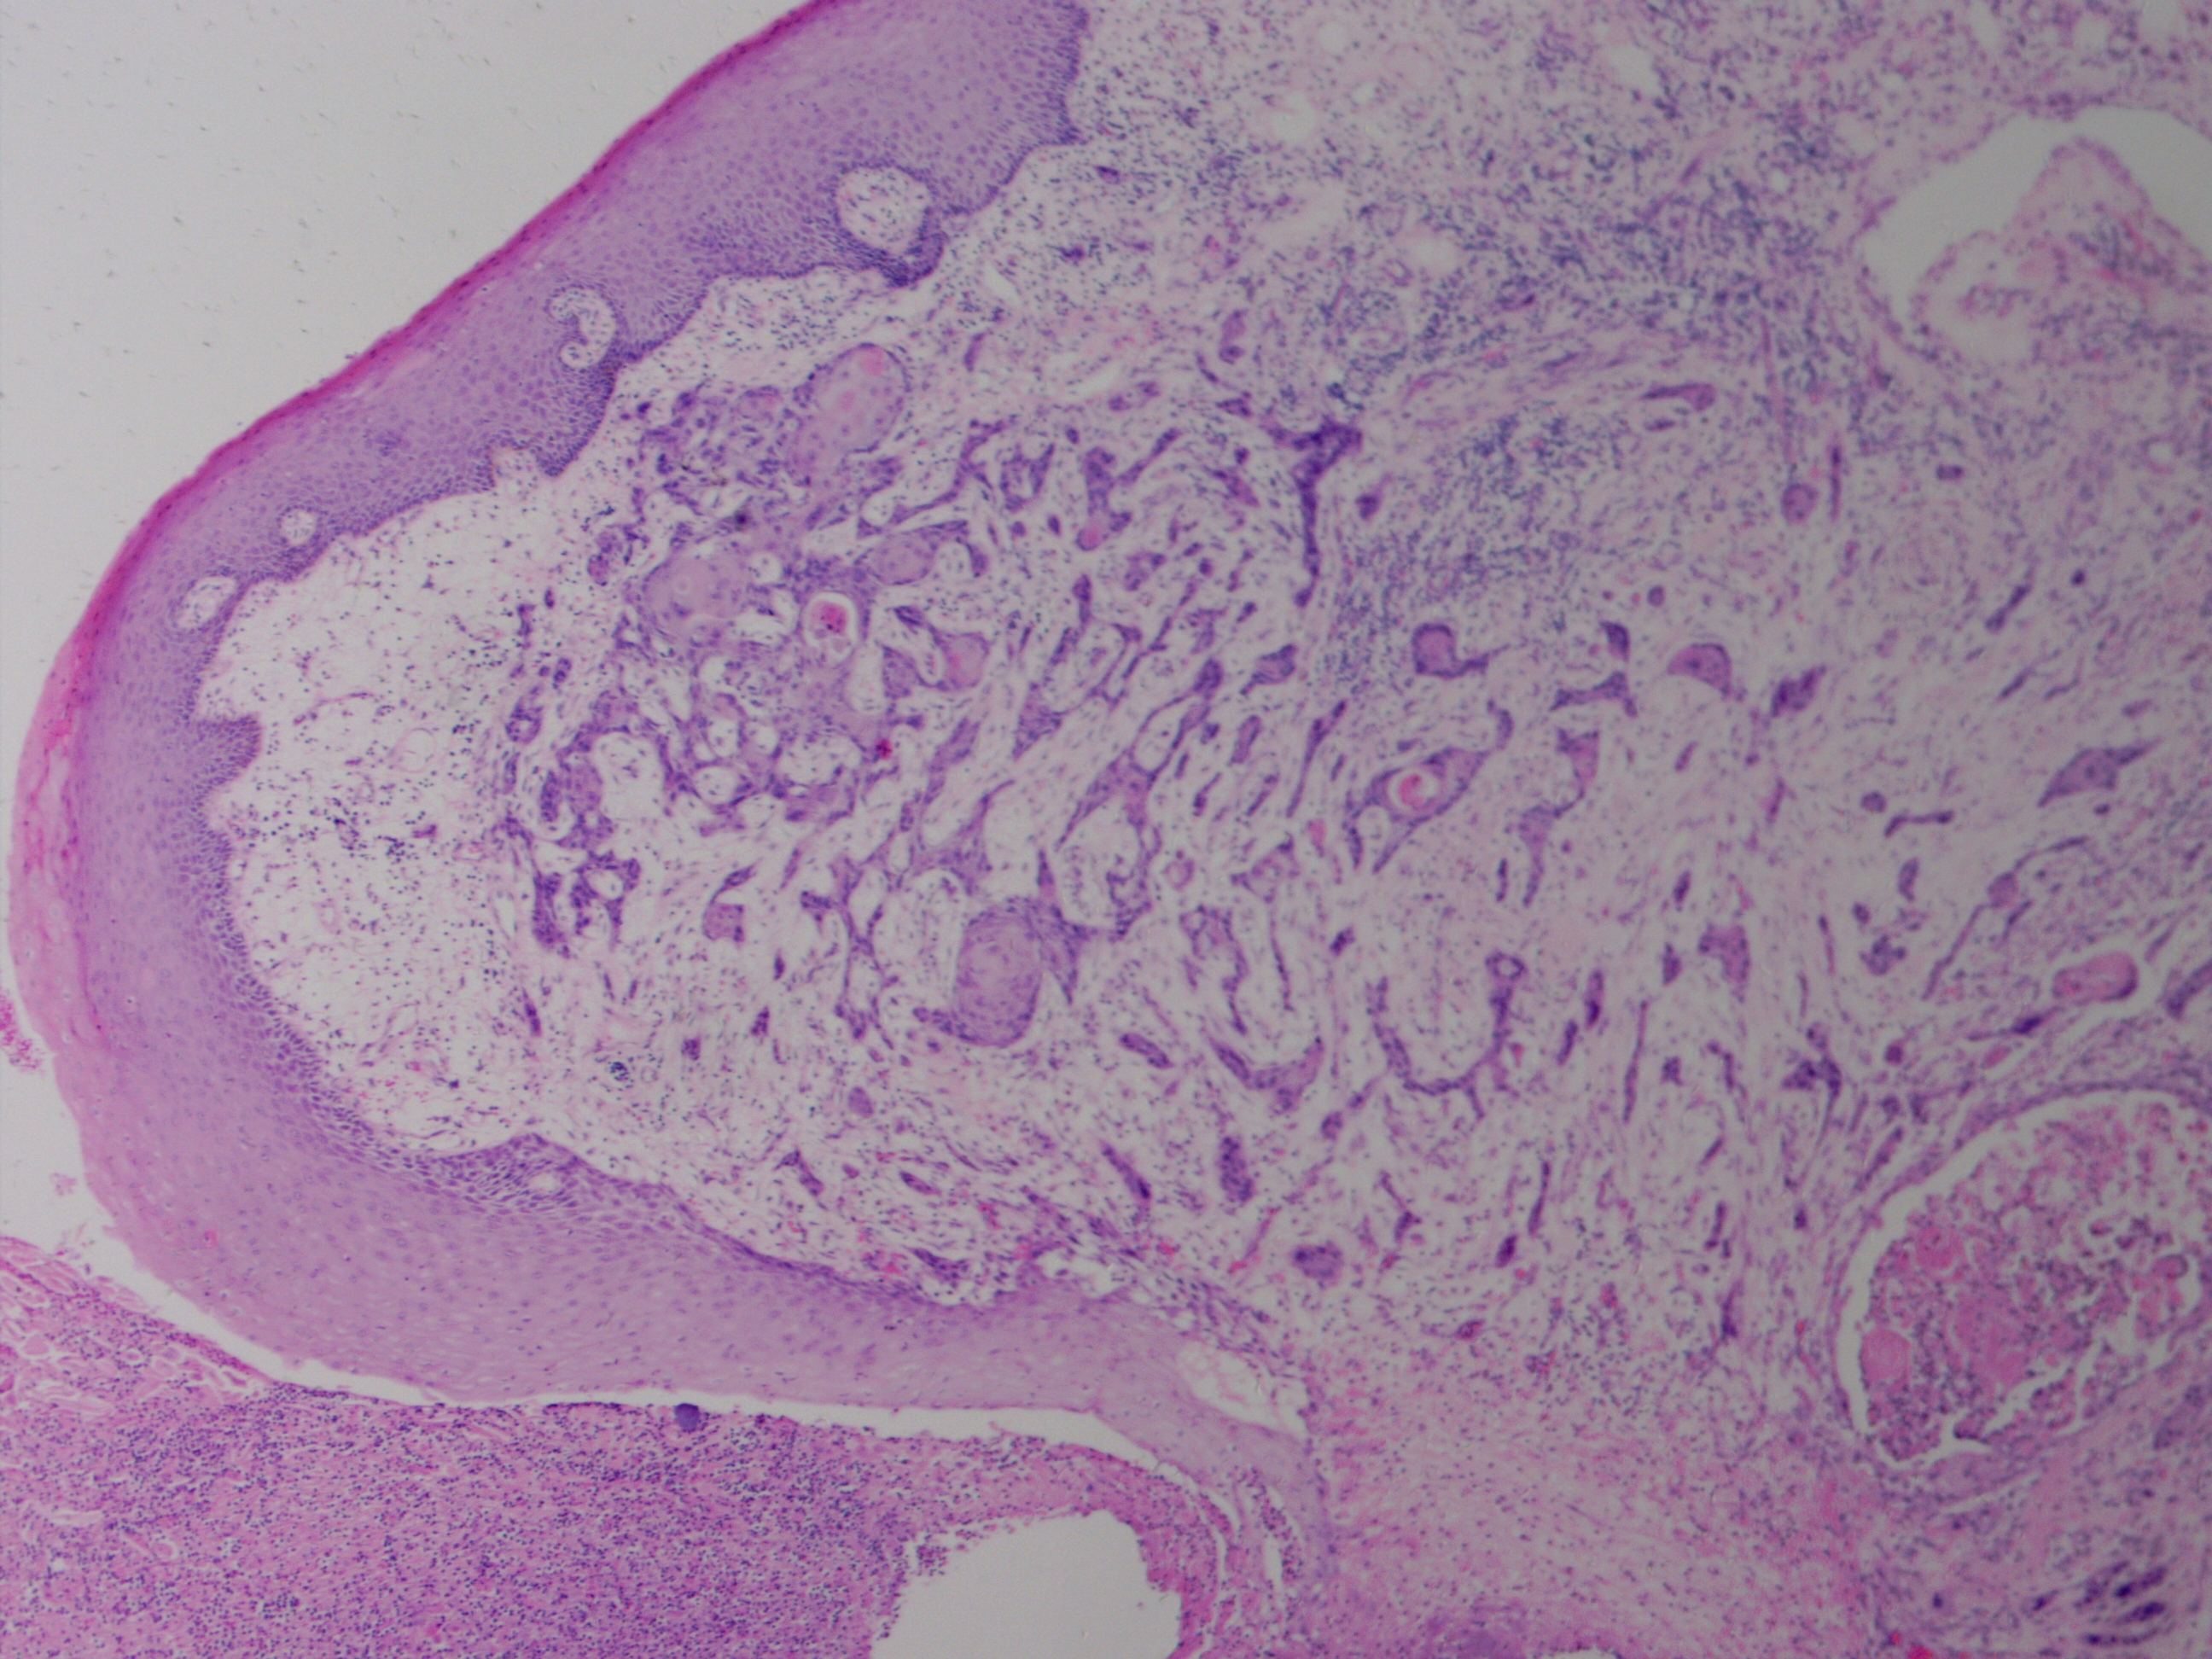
Image 1: H&E stain, total magnification 40×.
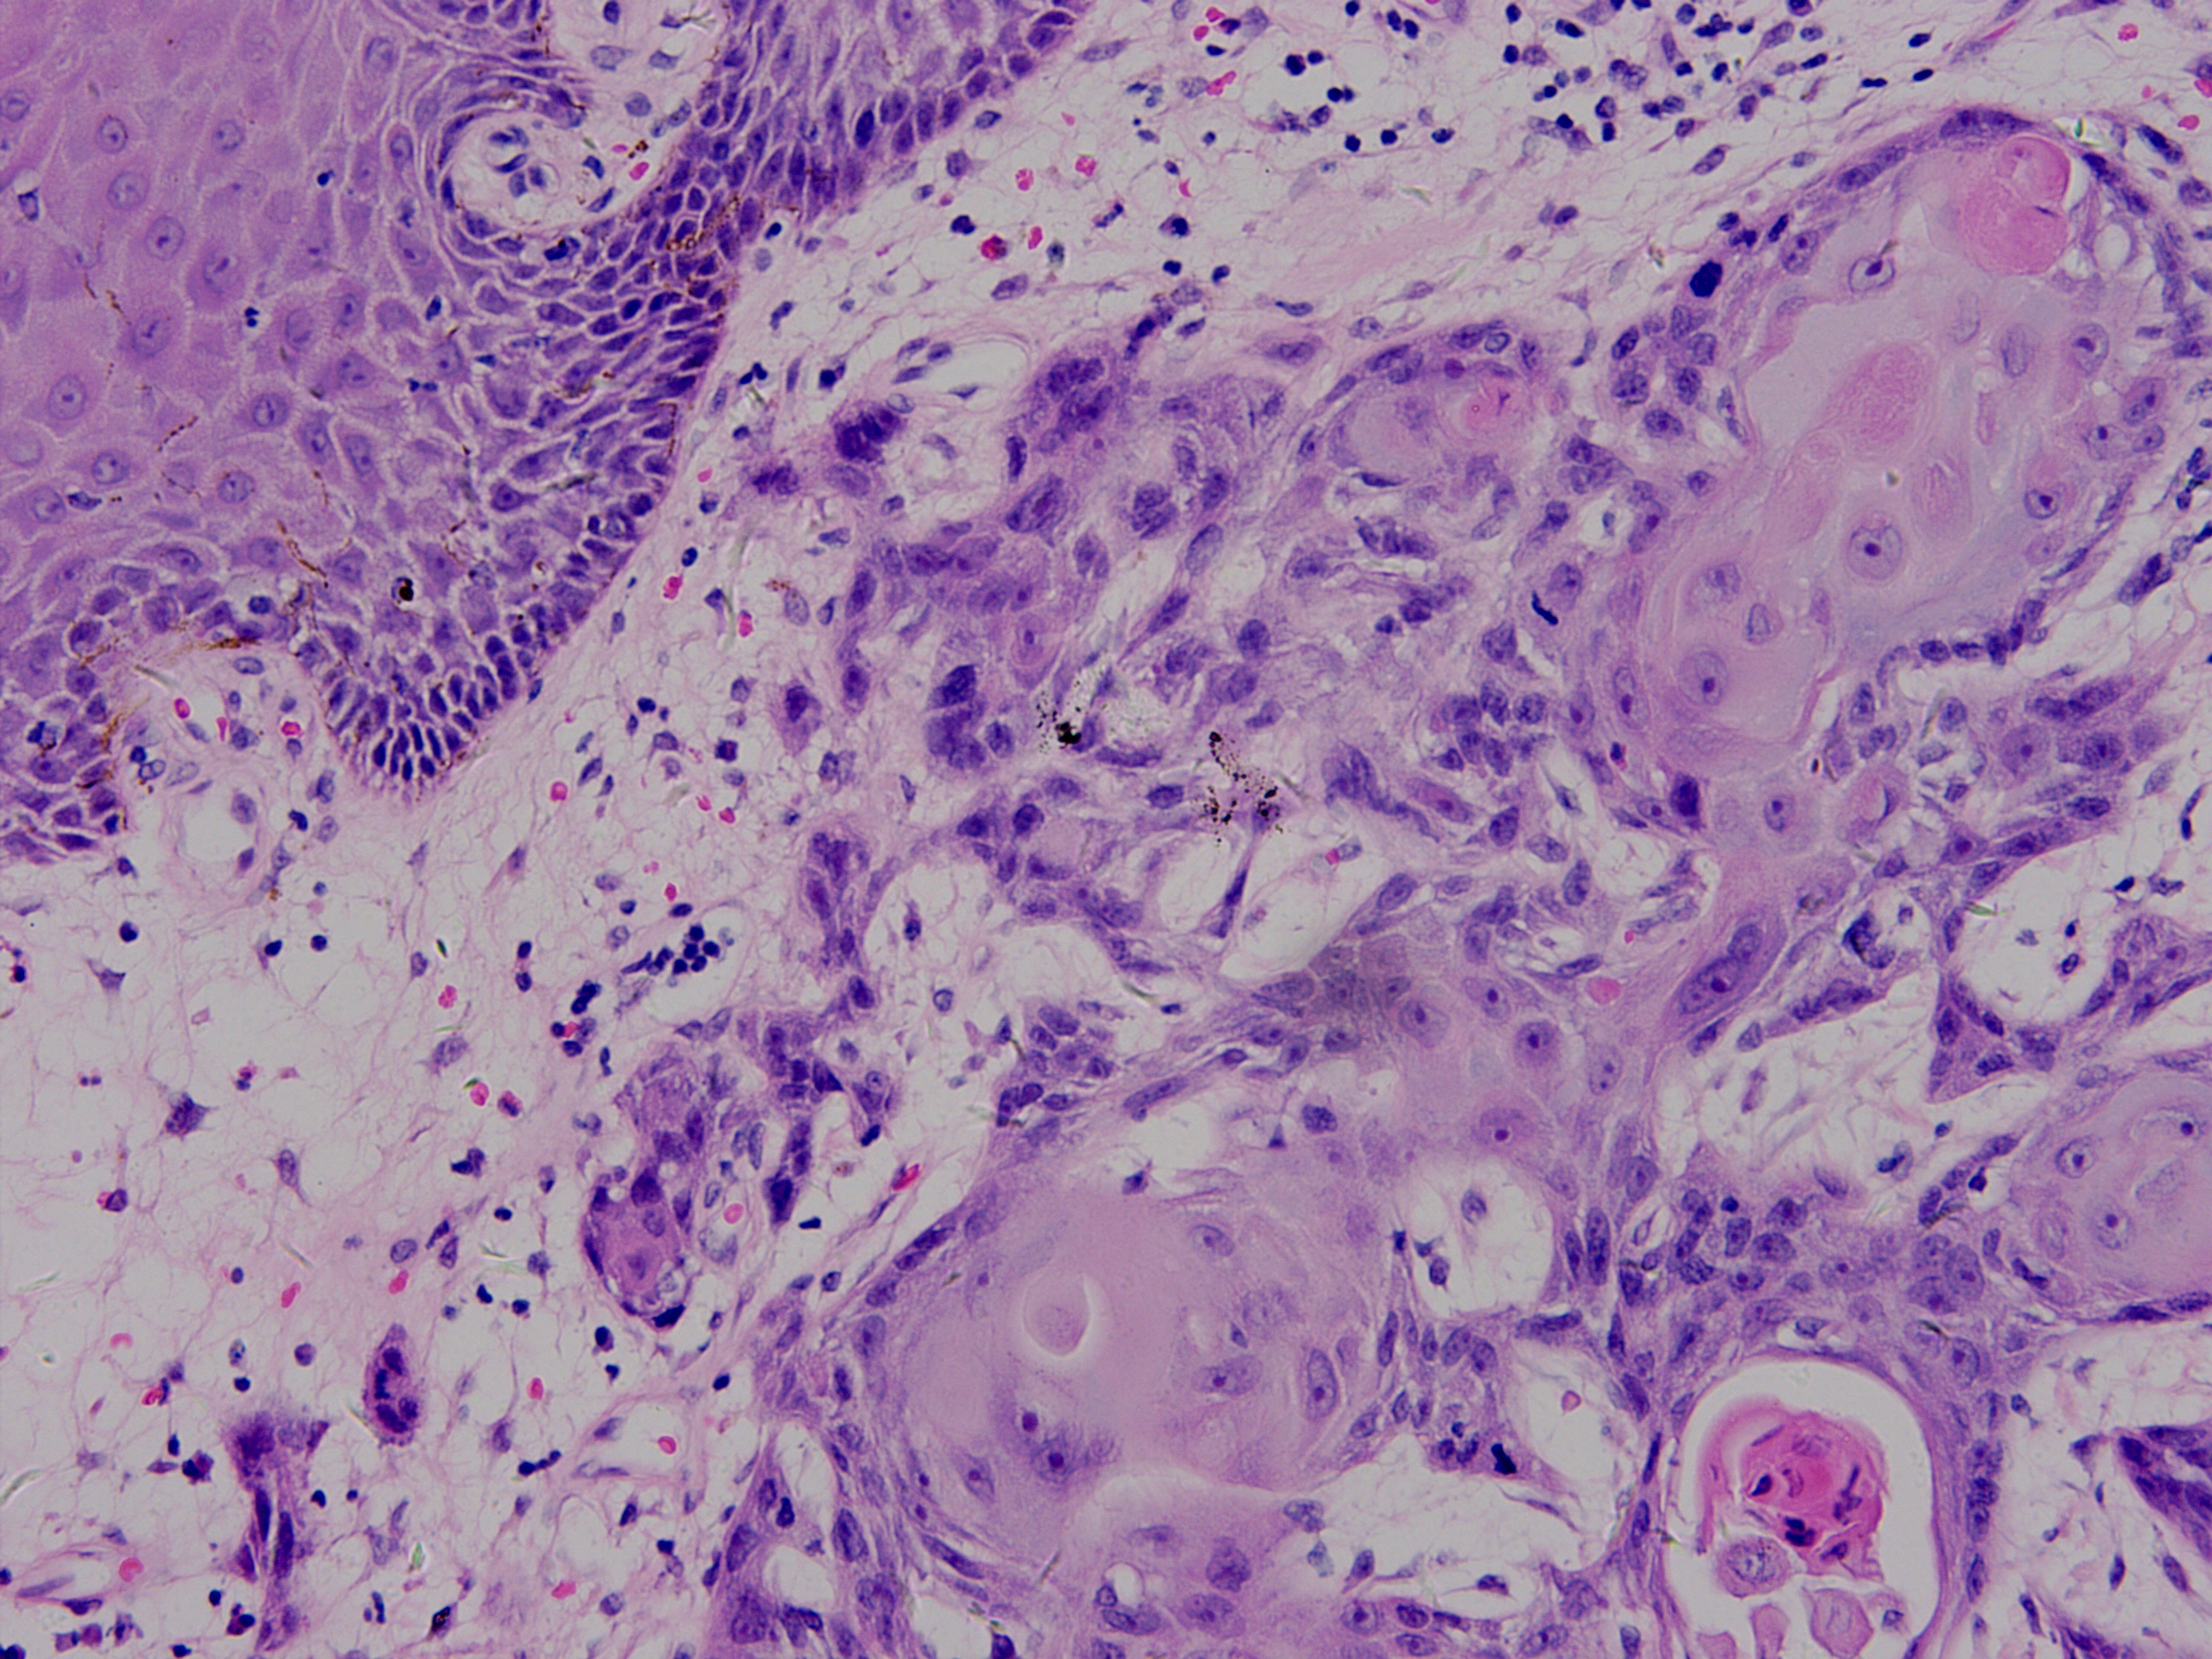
Image 2: H&E stain, total magnification 200×.
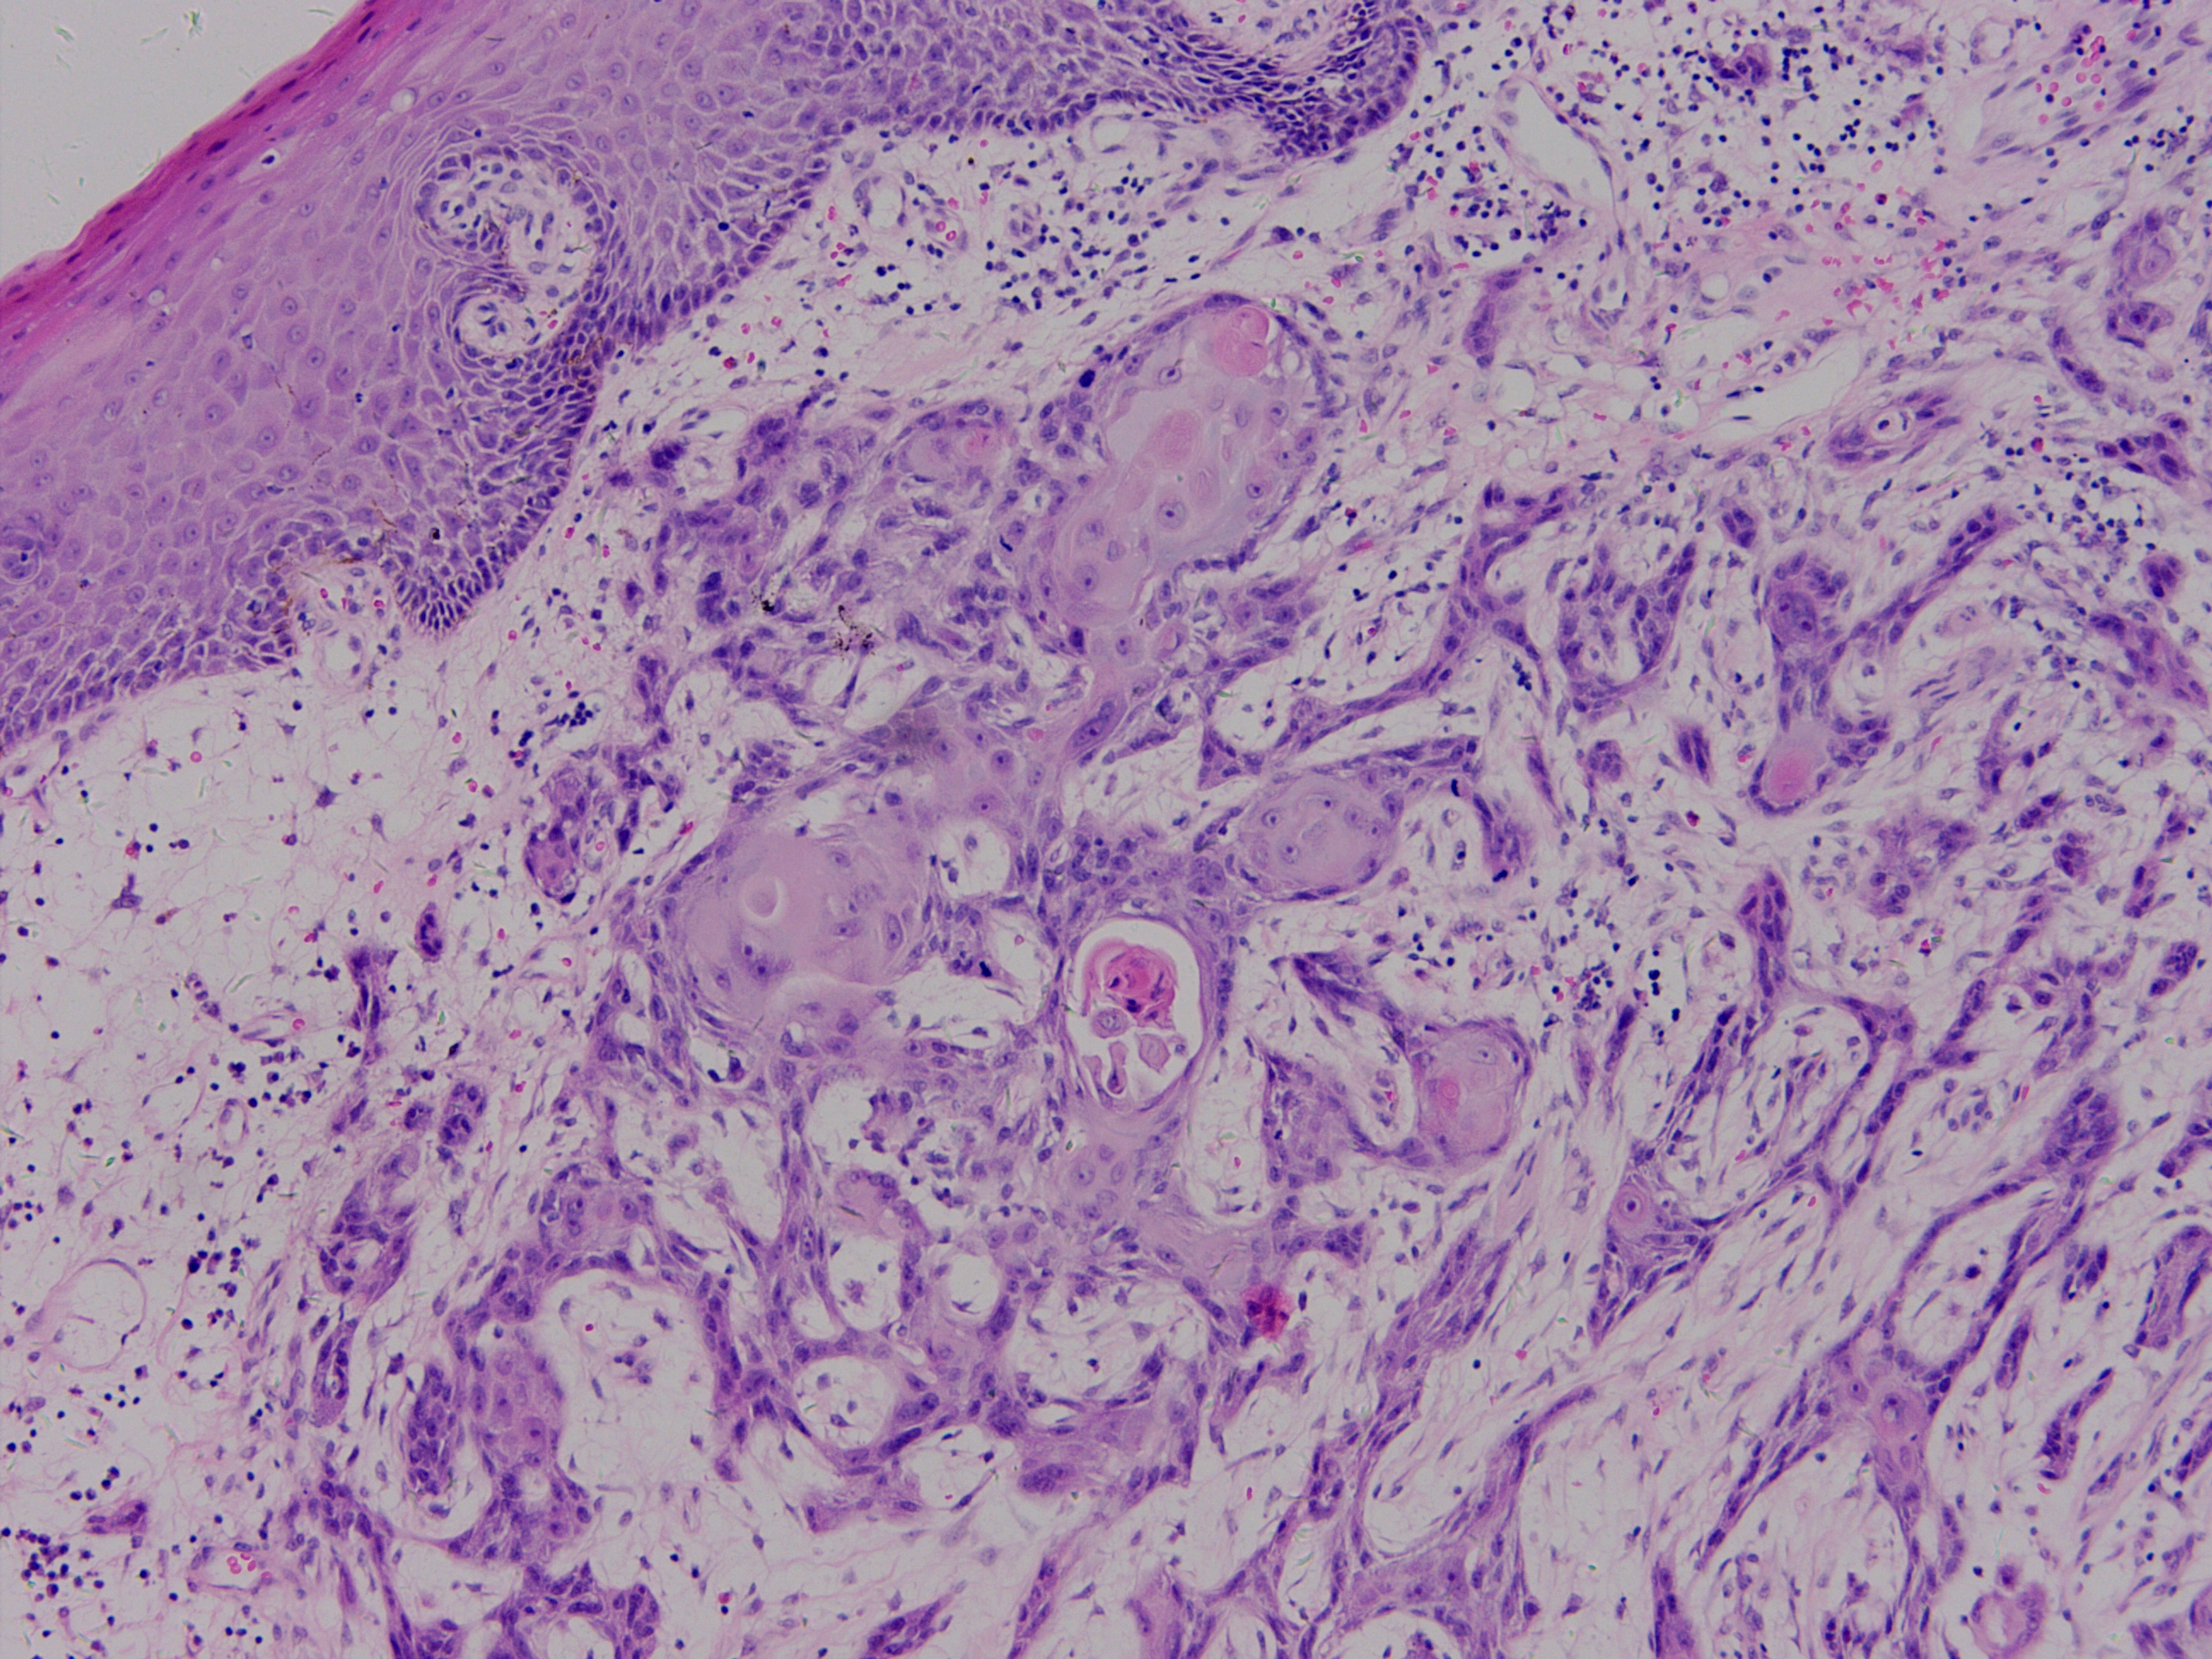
Image 3: H&E stain, total magnification 100×.
H&E-stained tissue from a patient who had surgery for a lesion of the tongue. The photos show the tumor.
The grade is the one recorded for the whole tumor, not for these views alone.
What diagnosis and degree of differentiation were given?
Squamous cell carcinoma (SCC), poorly differentiated.